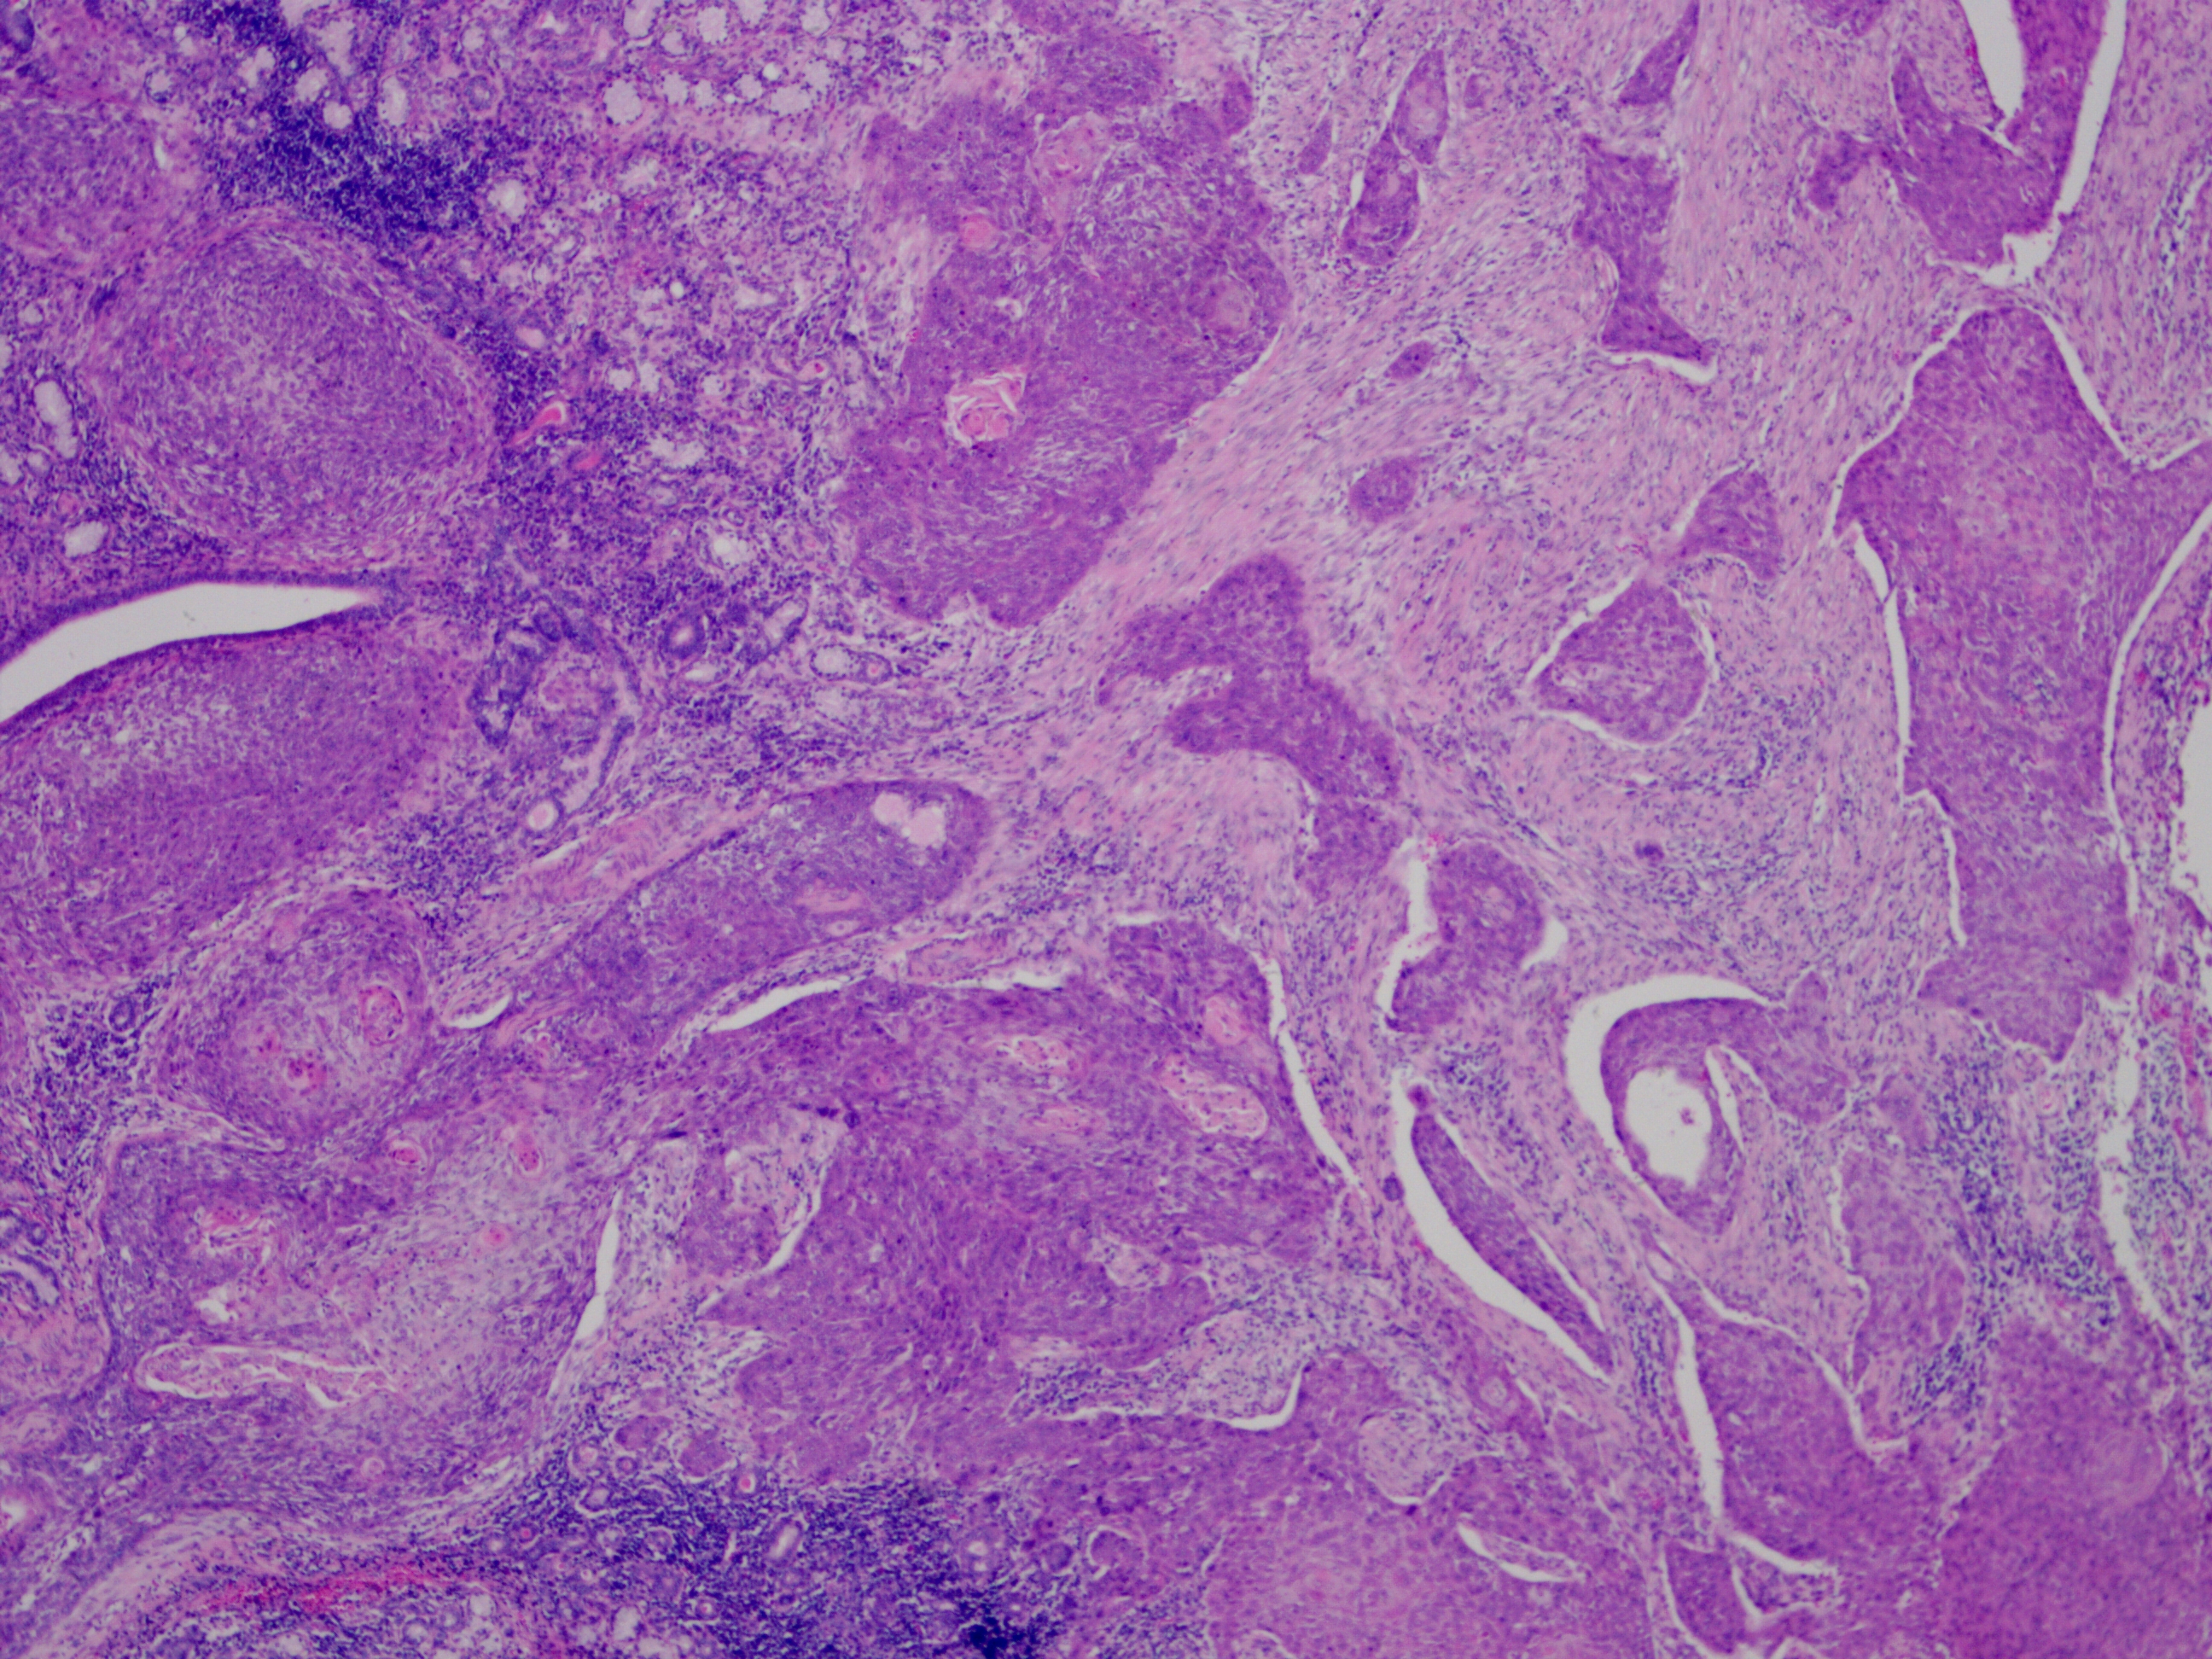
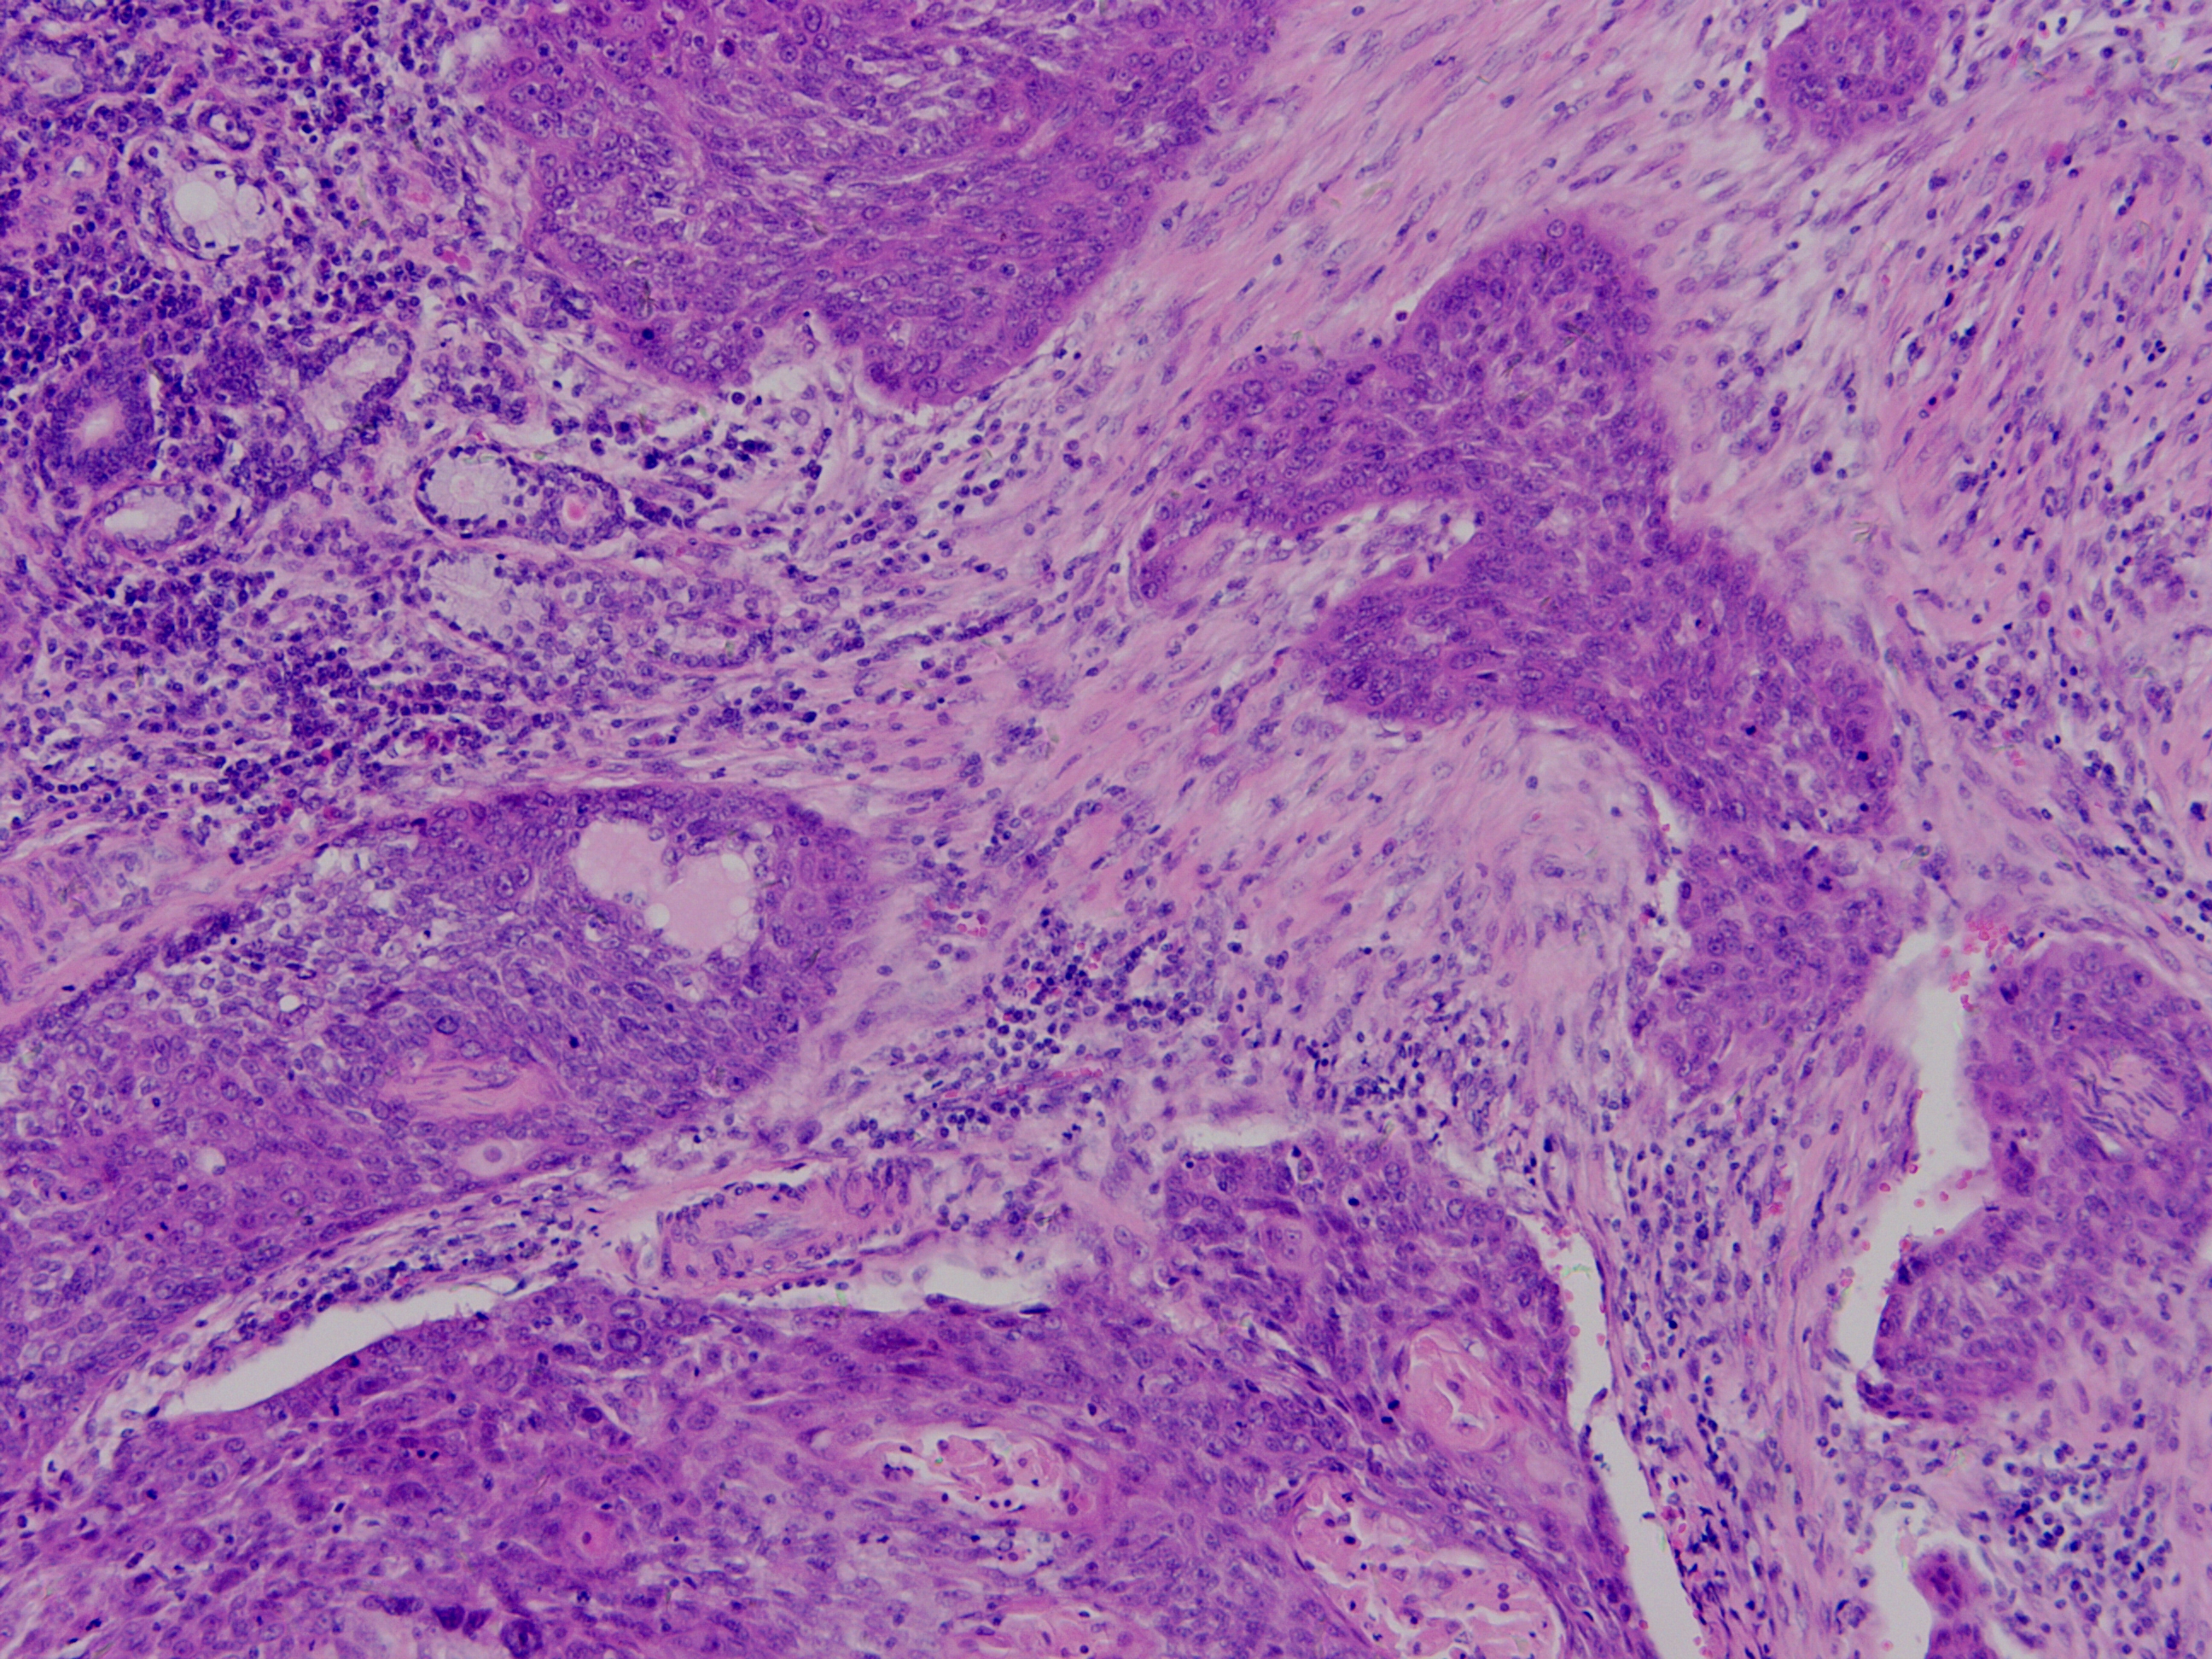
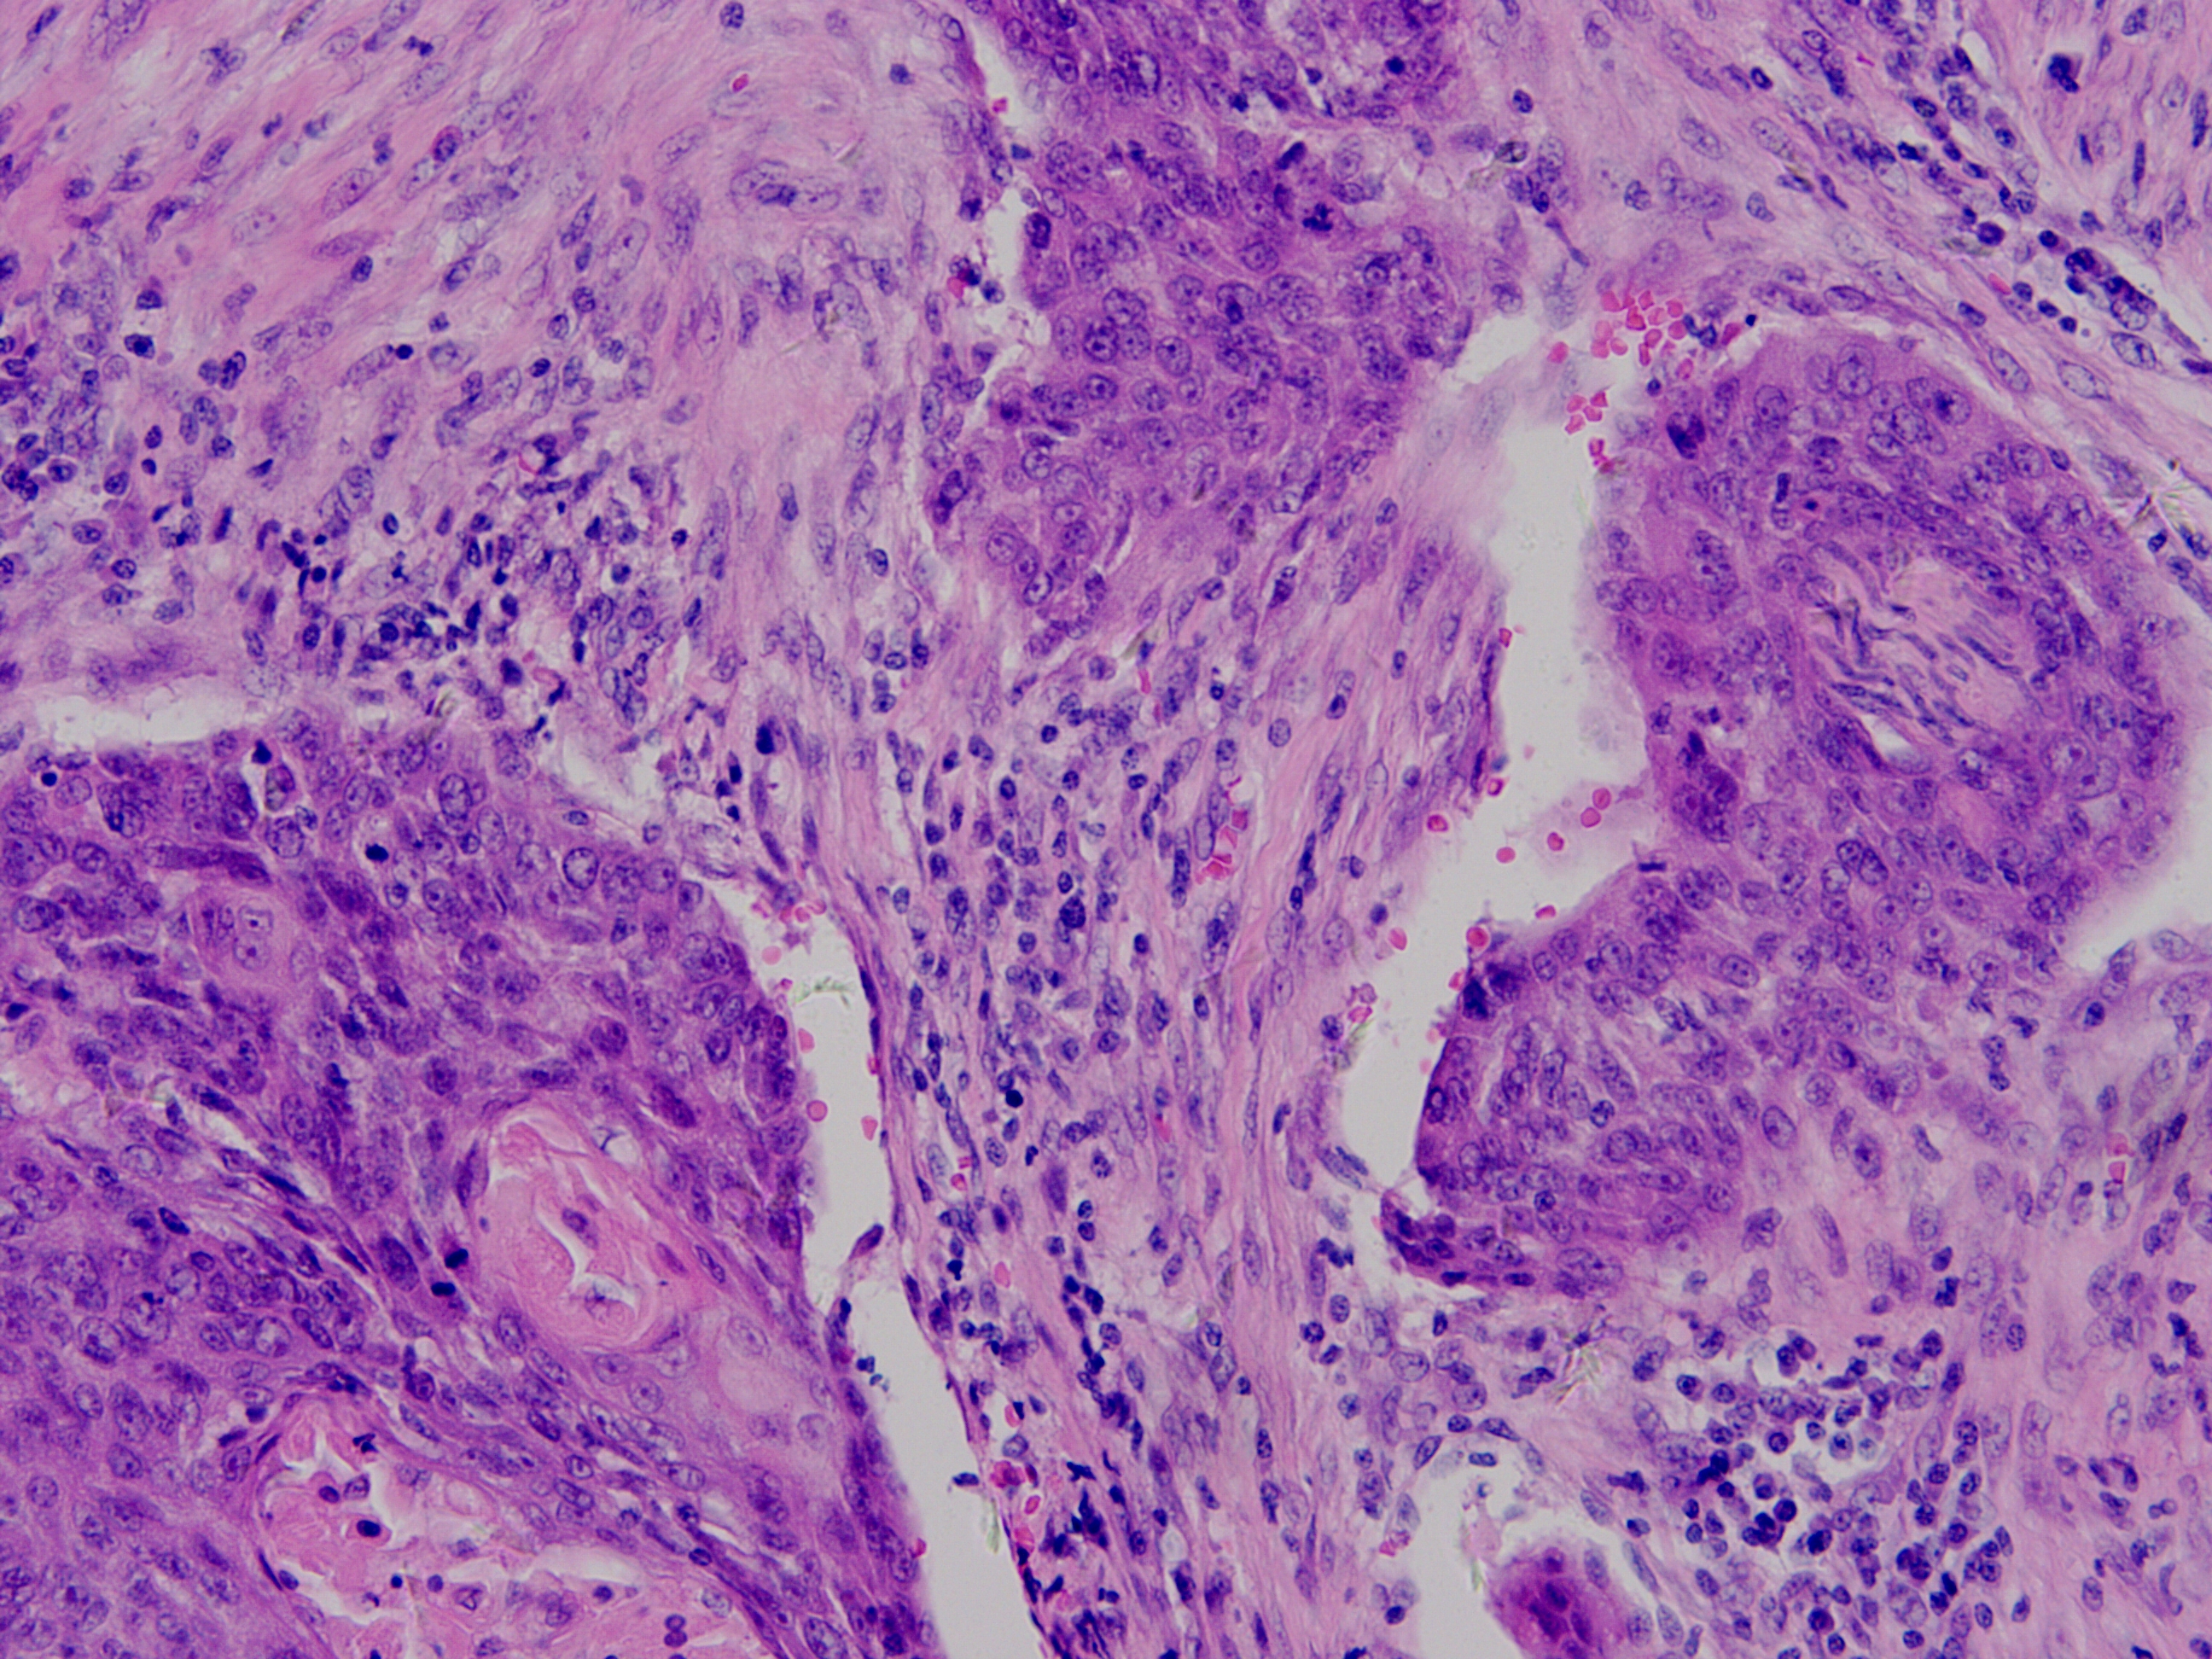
Paraffin section from the oropharynx or palate, H&E: three views of one area from the central part of the tumor at ×40, ×100 and ×200, in that order.
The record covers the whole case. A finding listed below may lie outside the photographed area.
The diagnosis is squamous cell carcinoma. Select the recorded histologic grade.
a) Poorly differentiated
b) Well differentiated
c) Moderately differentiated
Answer: b) Well differentiated.
The record notes perineural invasion and lymph node metastasis. No evidence of vascular invasion is recorded. The resection margin was recorded as negative.